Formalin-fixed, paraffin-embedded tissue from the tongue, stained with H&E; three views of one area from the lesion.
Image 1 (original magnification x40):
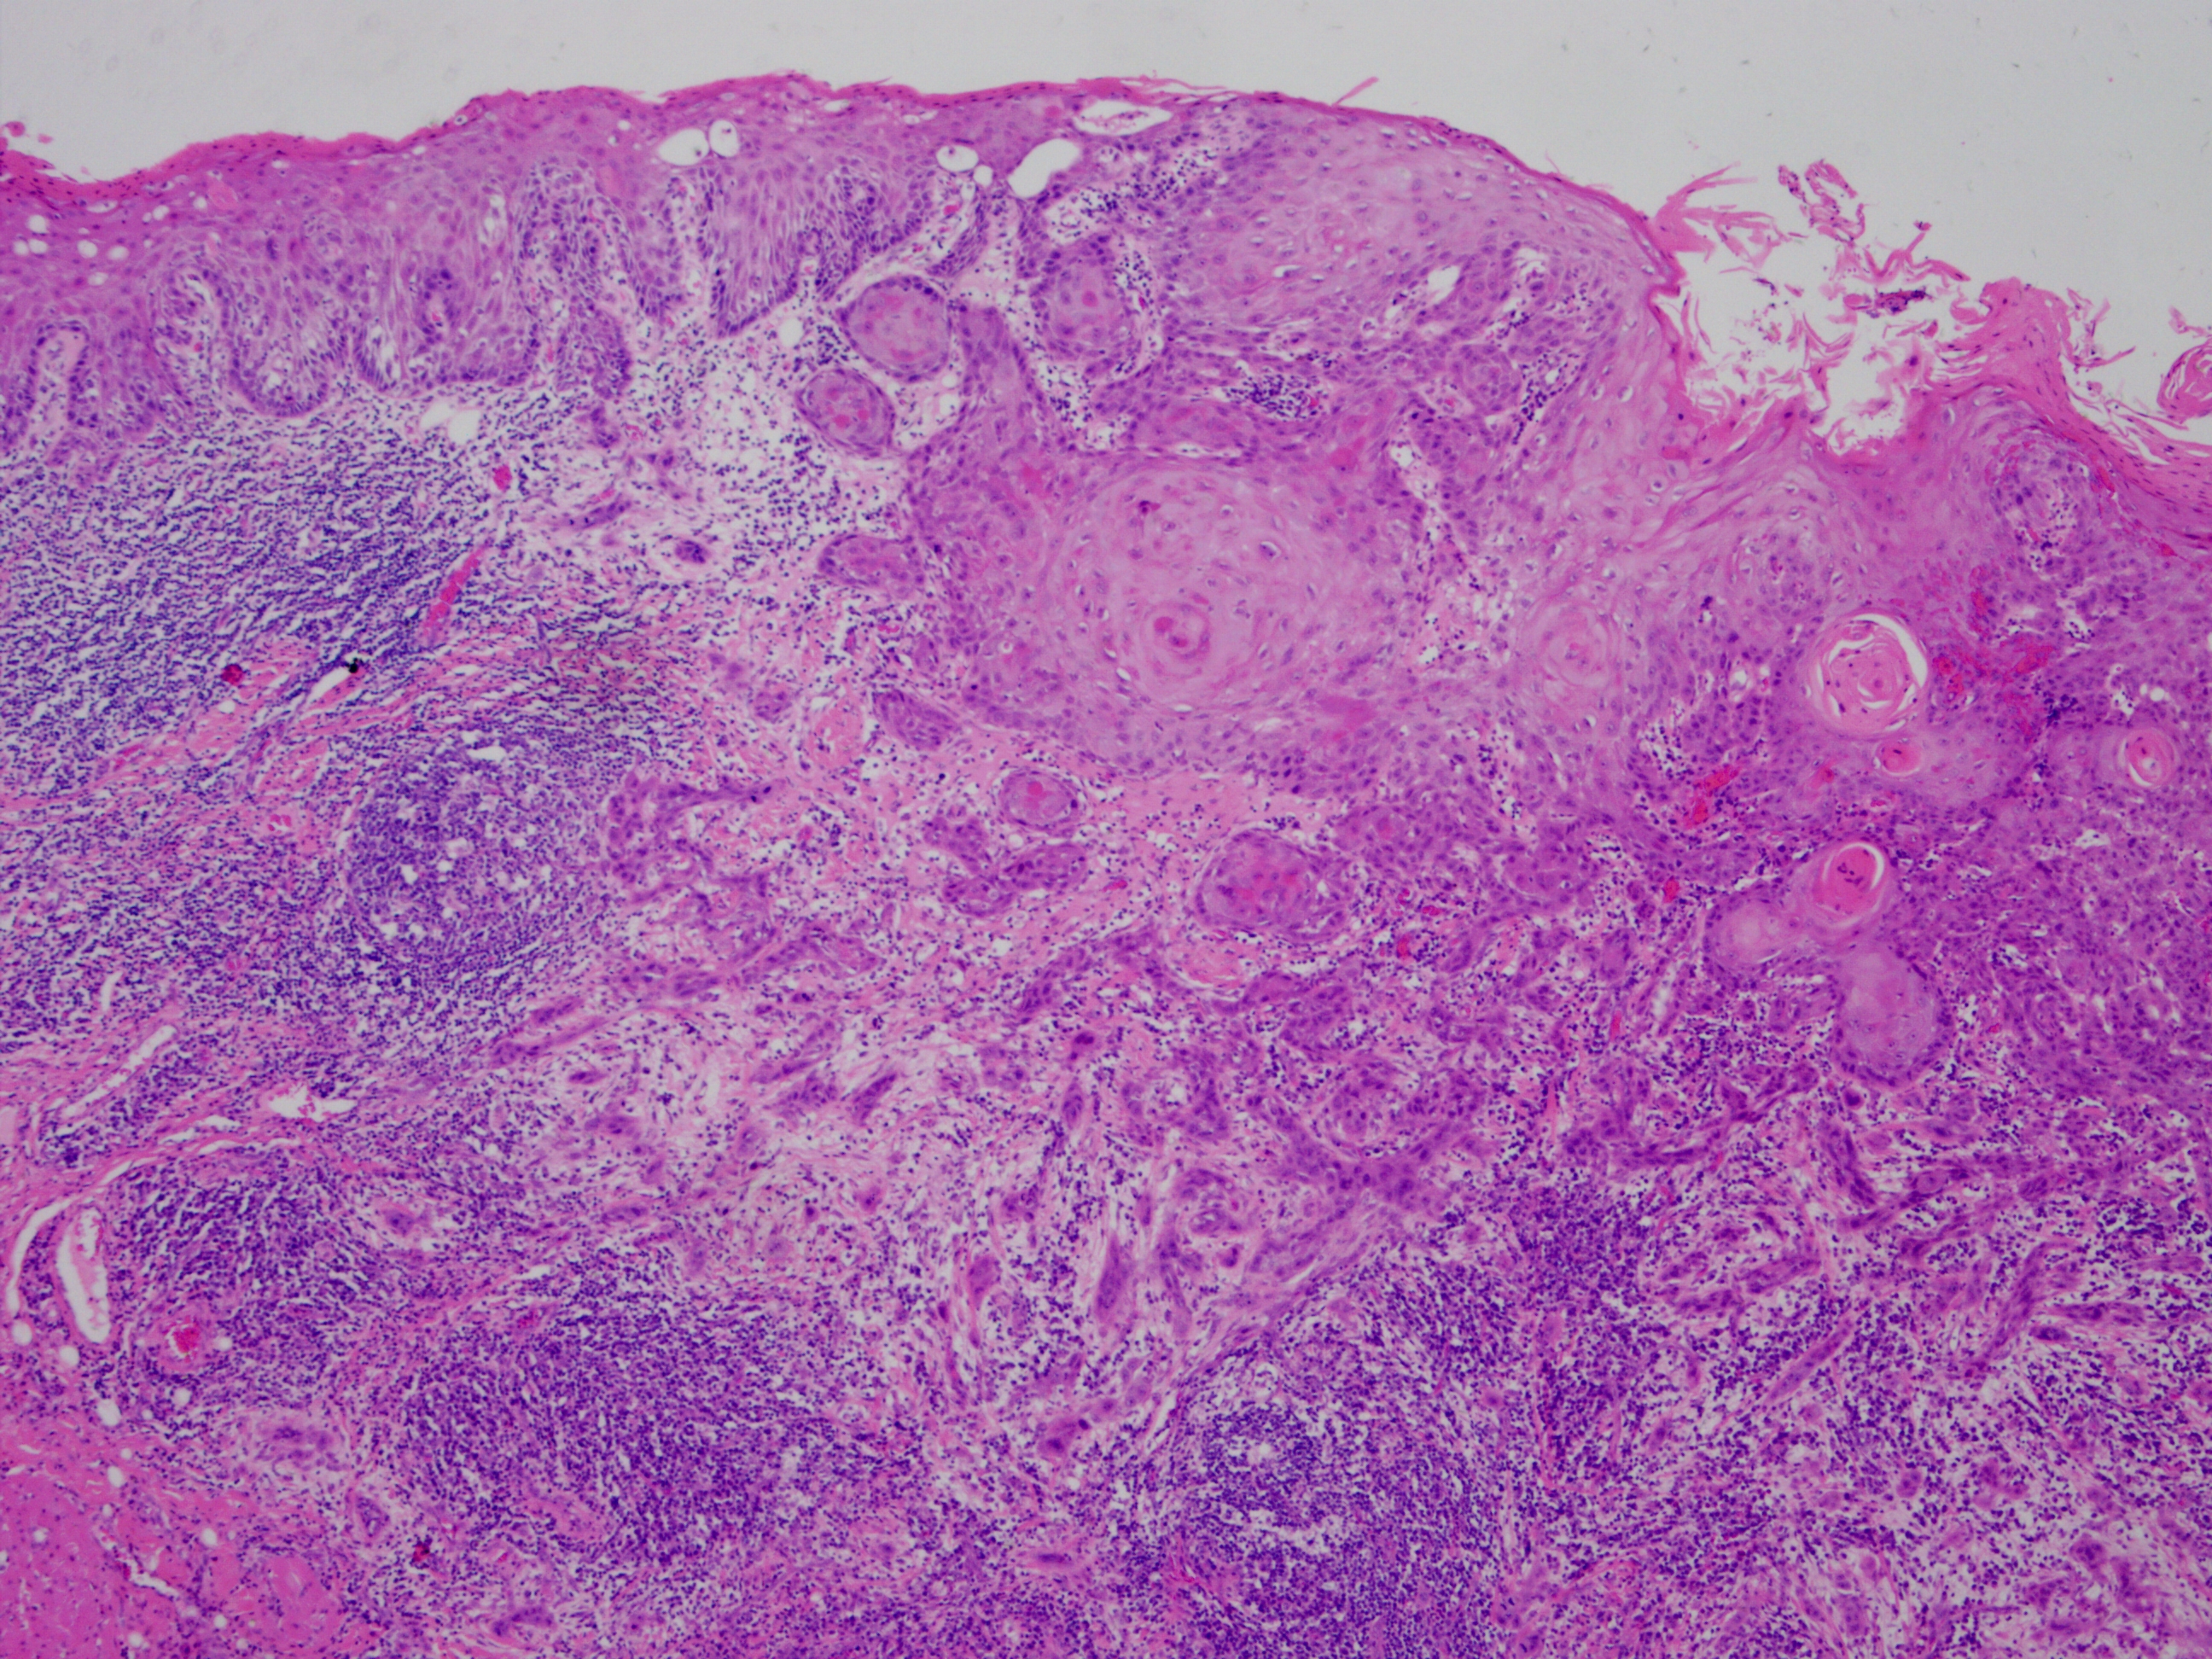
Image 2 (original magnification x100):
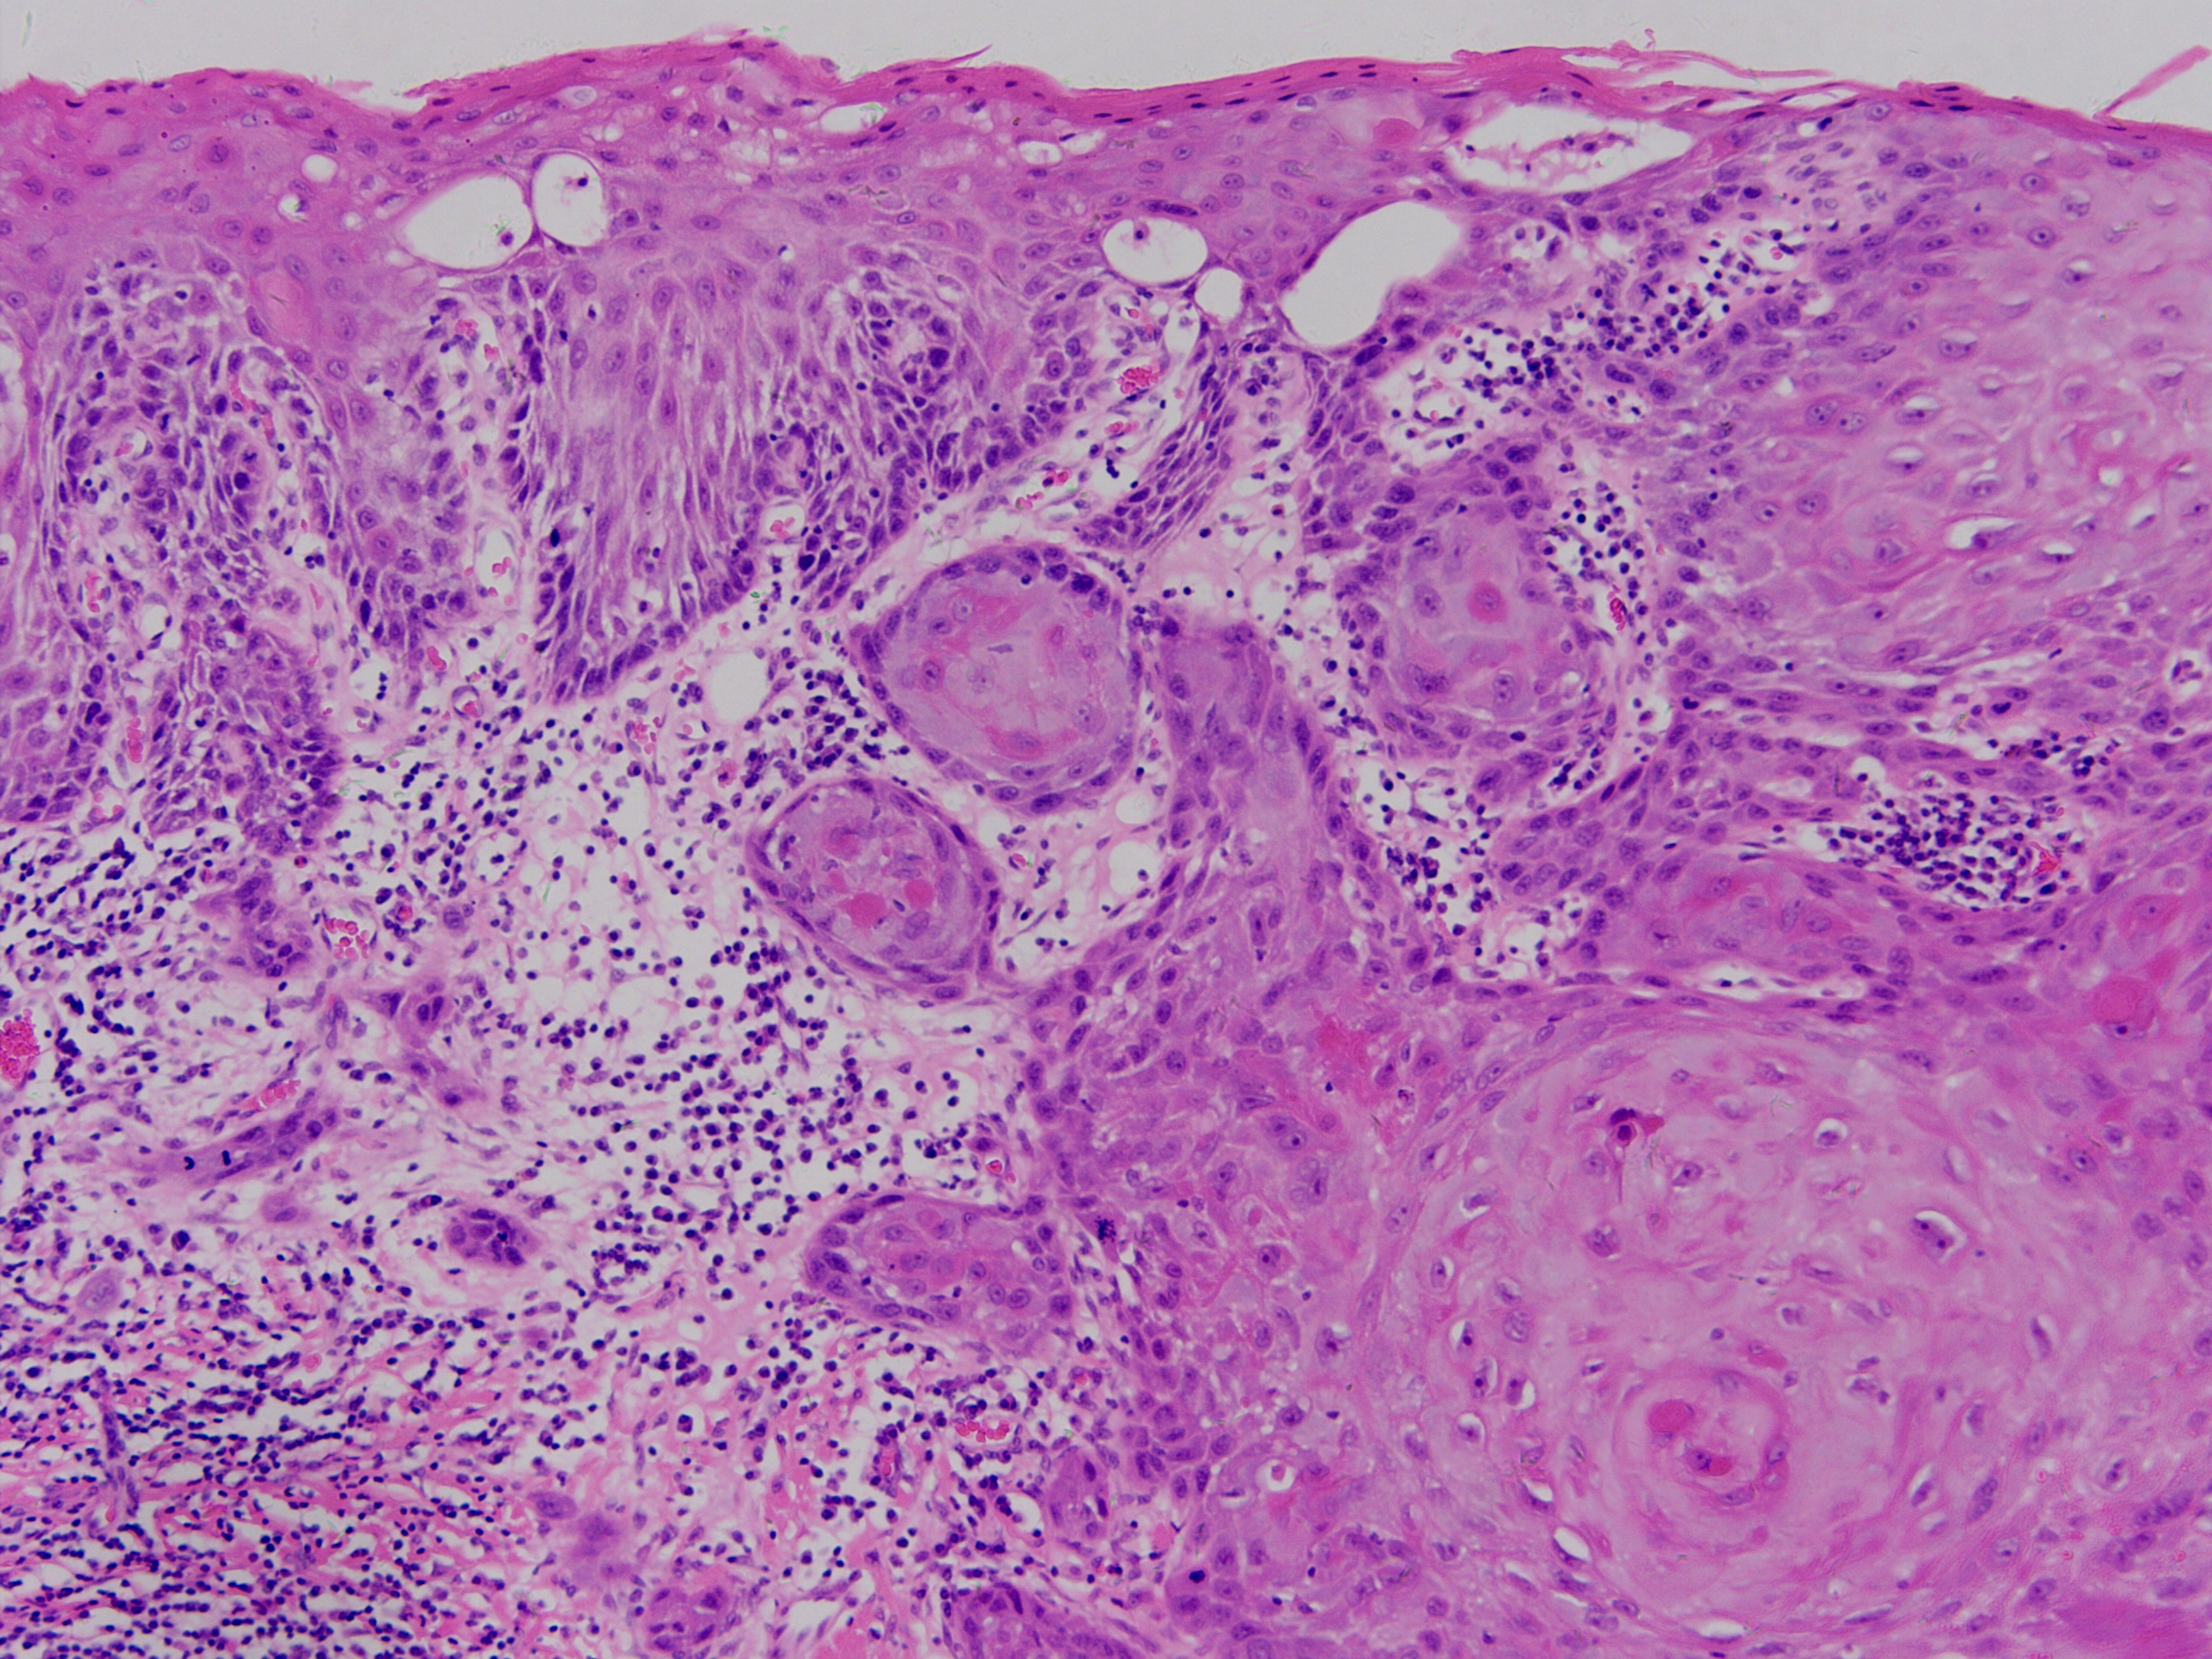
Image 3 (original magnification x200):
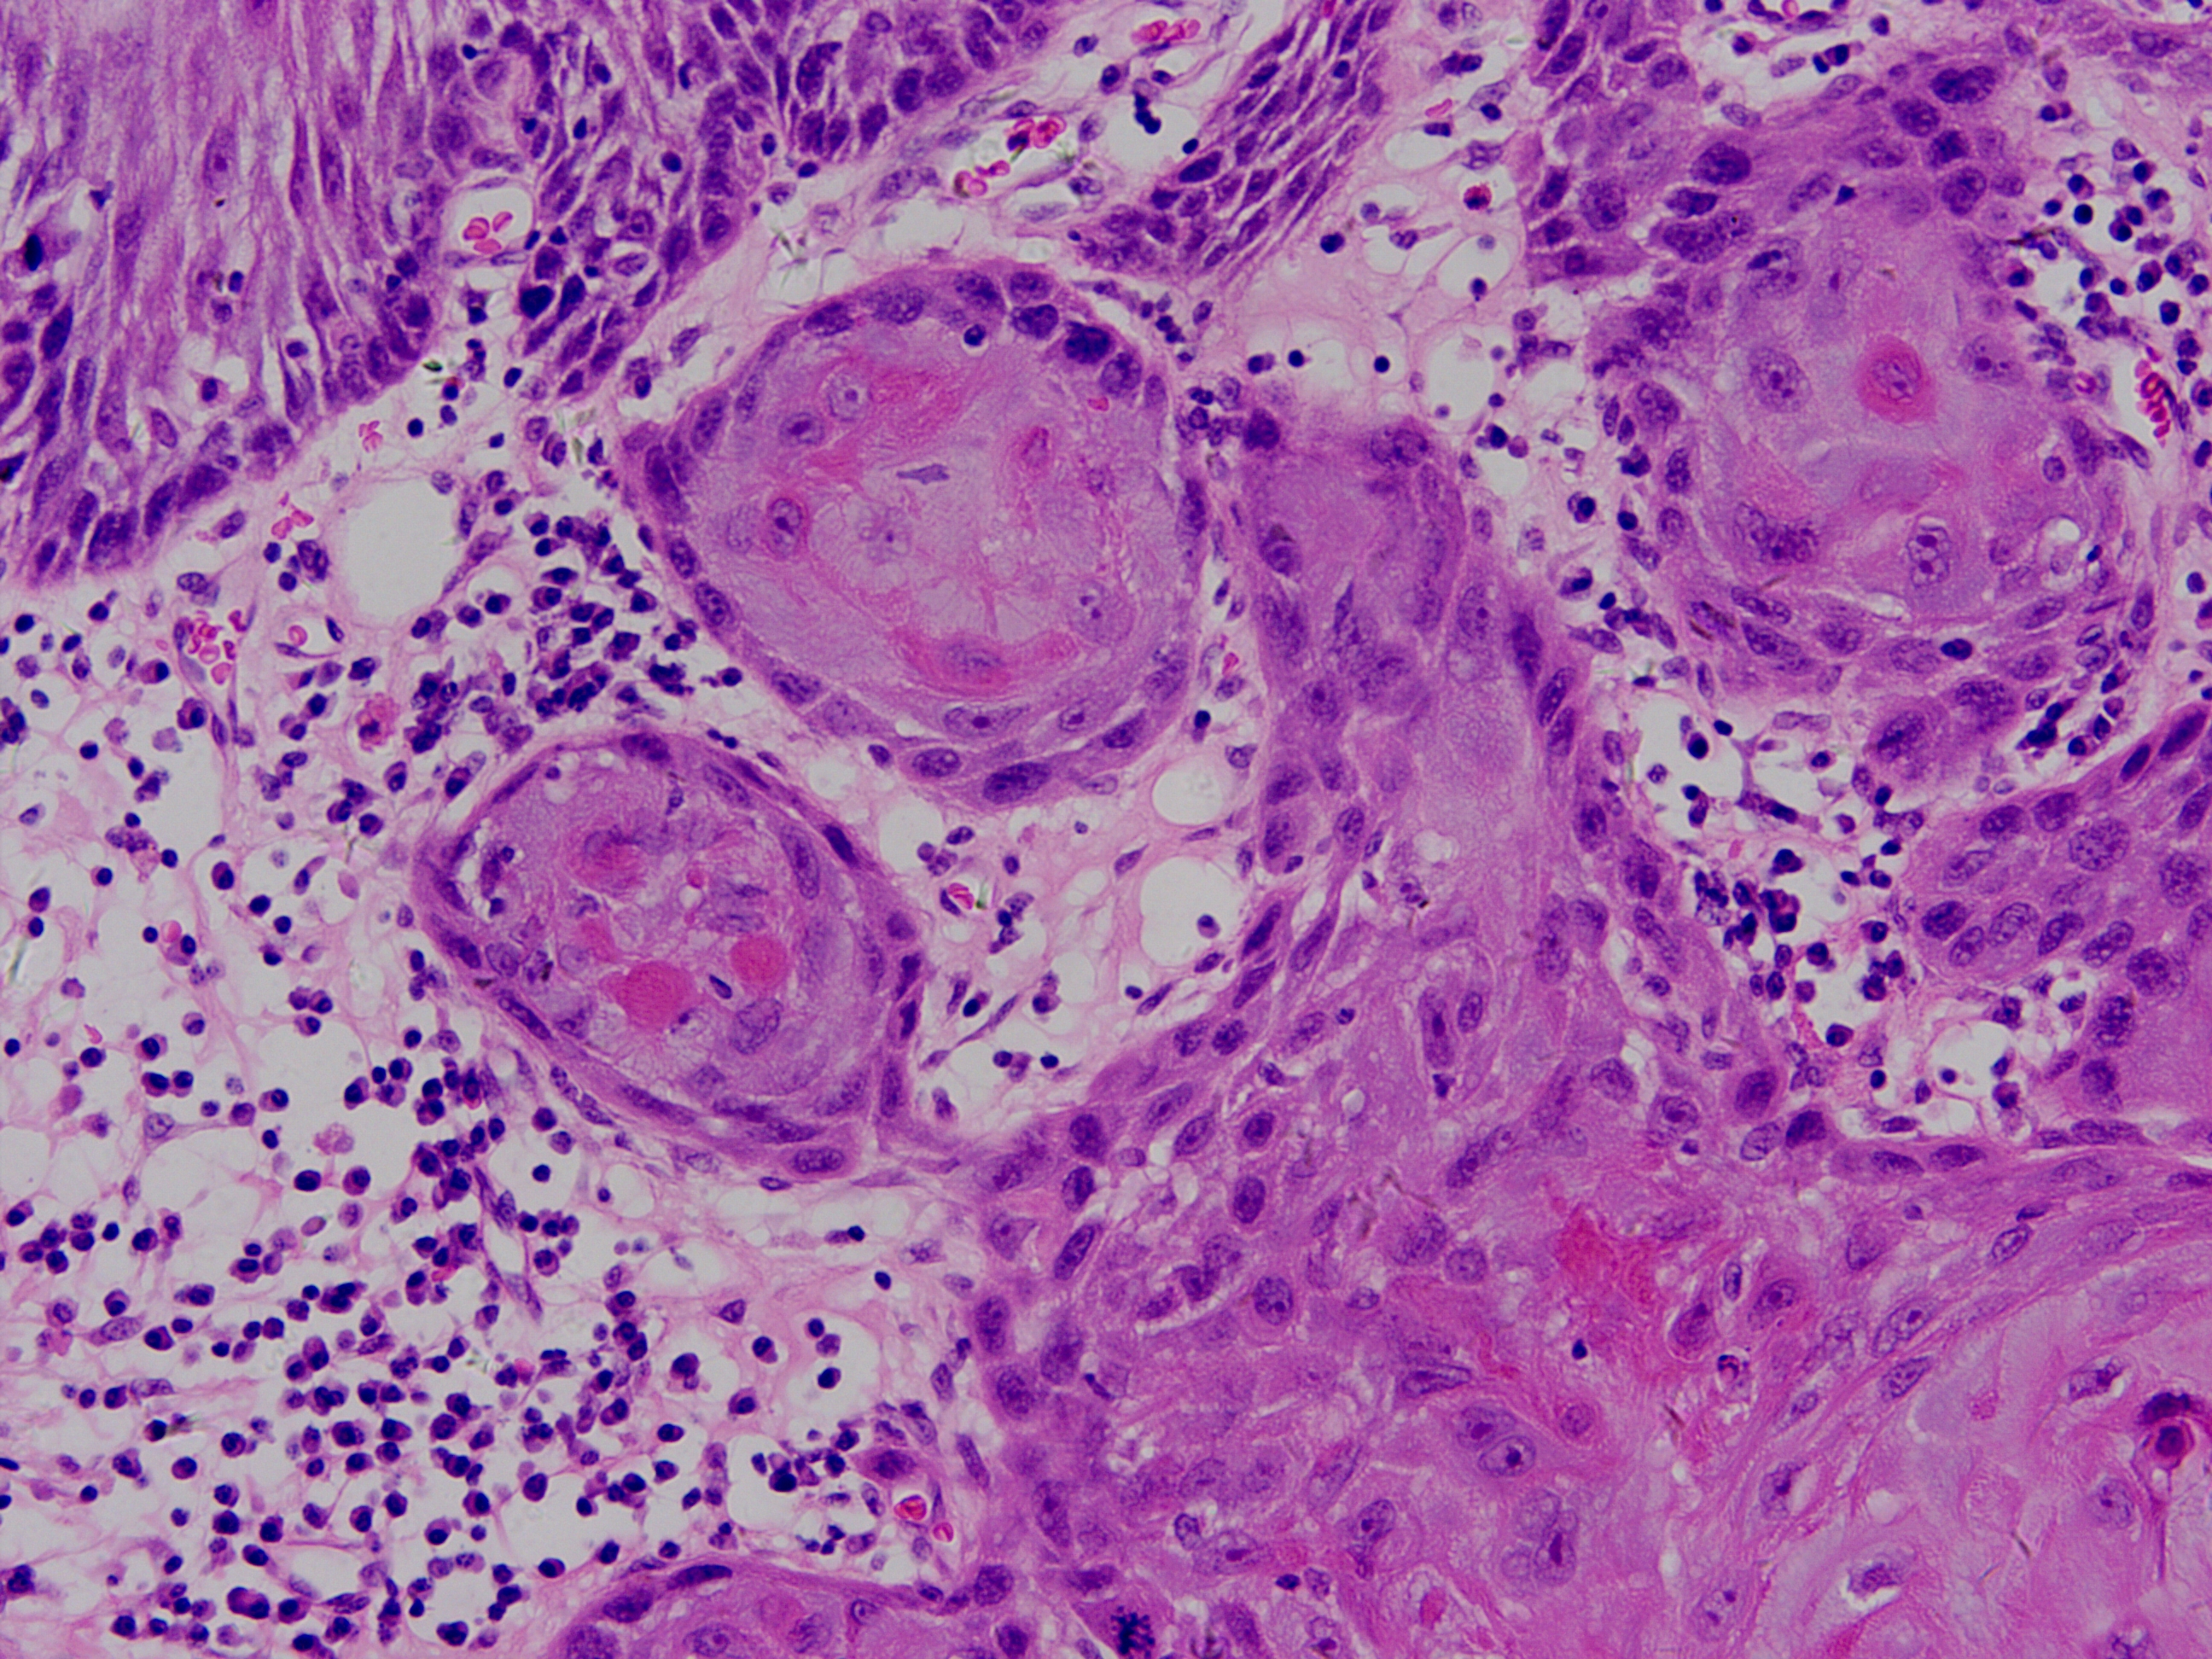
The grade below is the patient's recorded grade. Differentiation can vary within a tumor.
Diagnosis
Moderately differentiated oral squamous cell carcinoma.